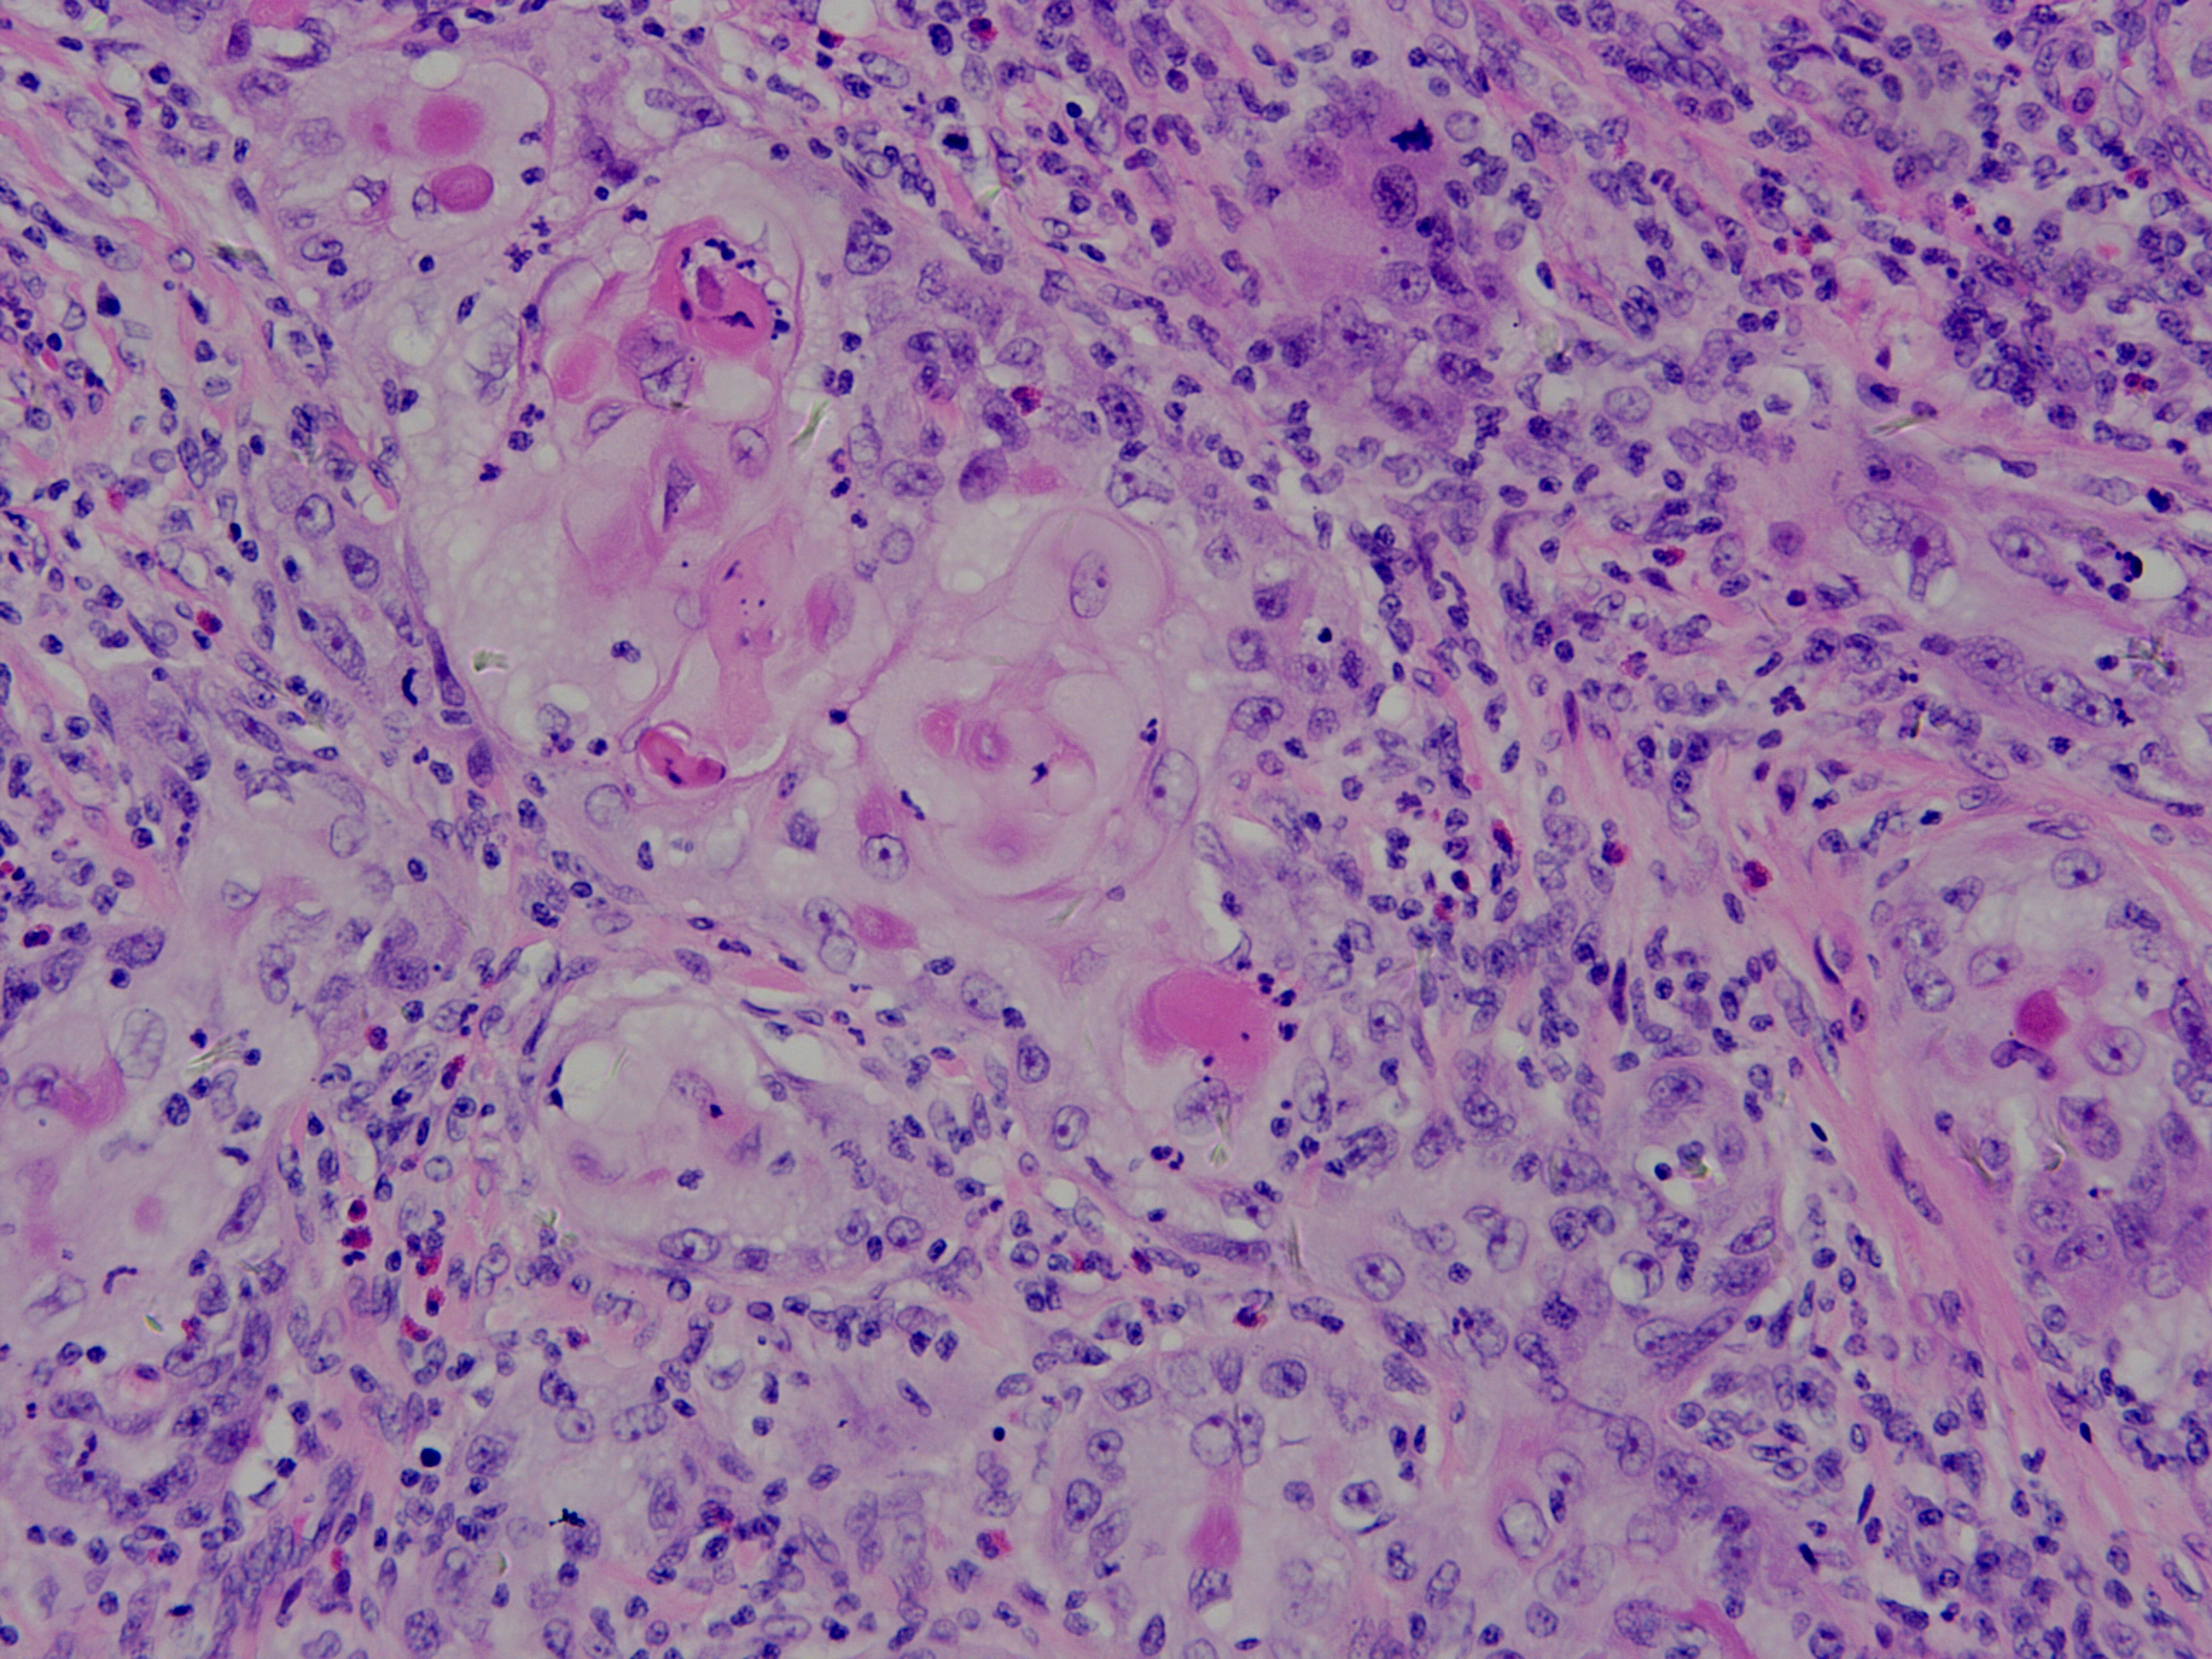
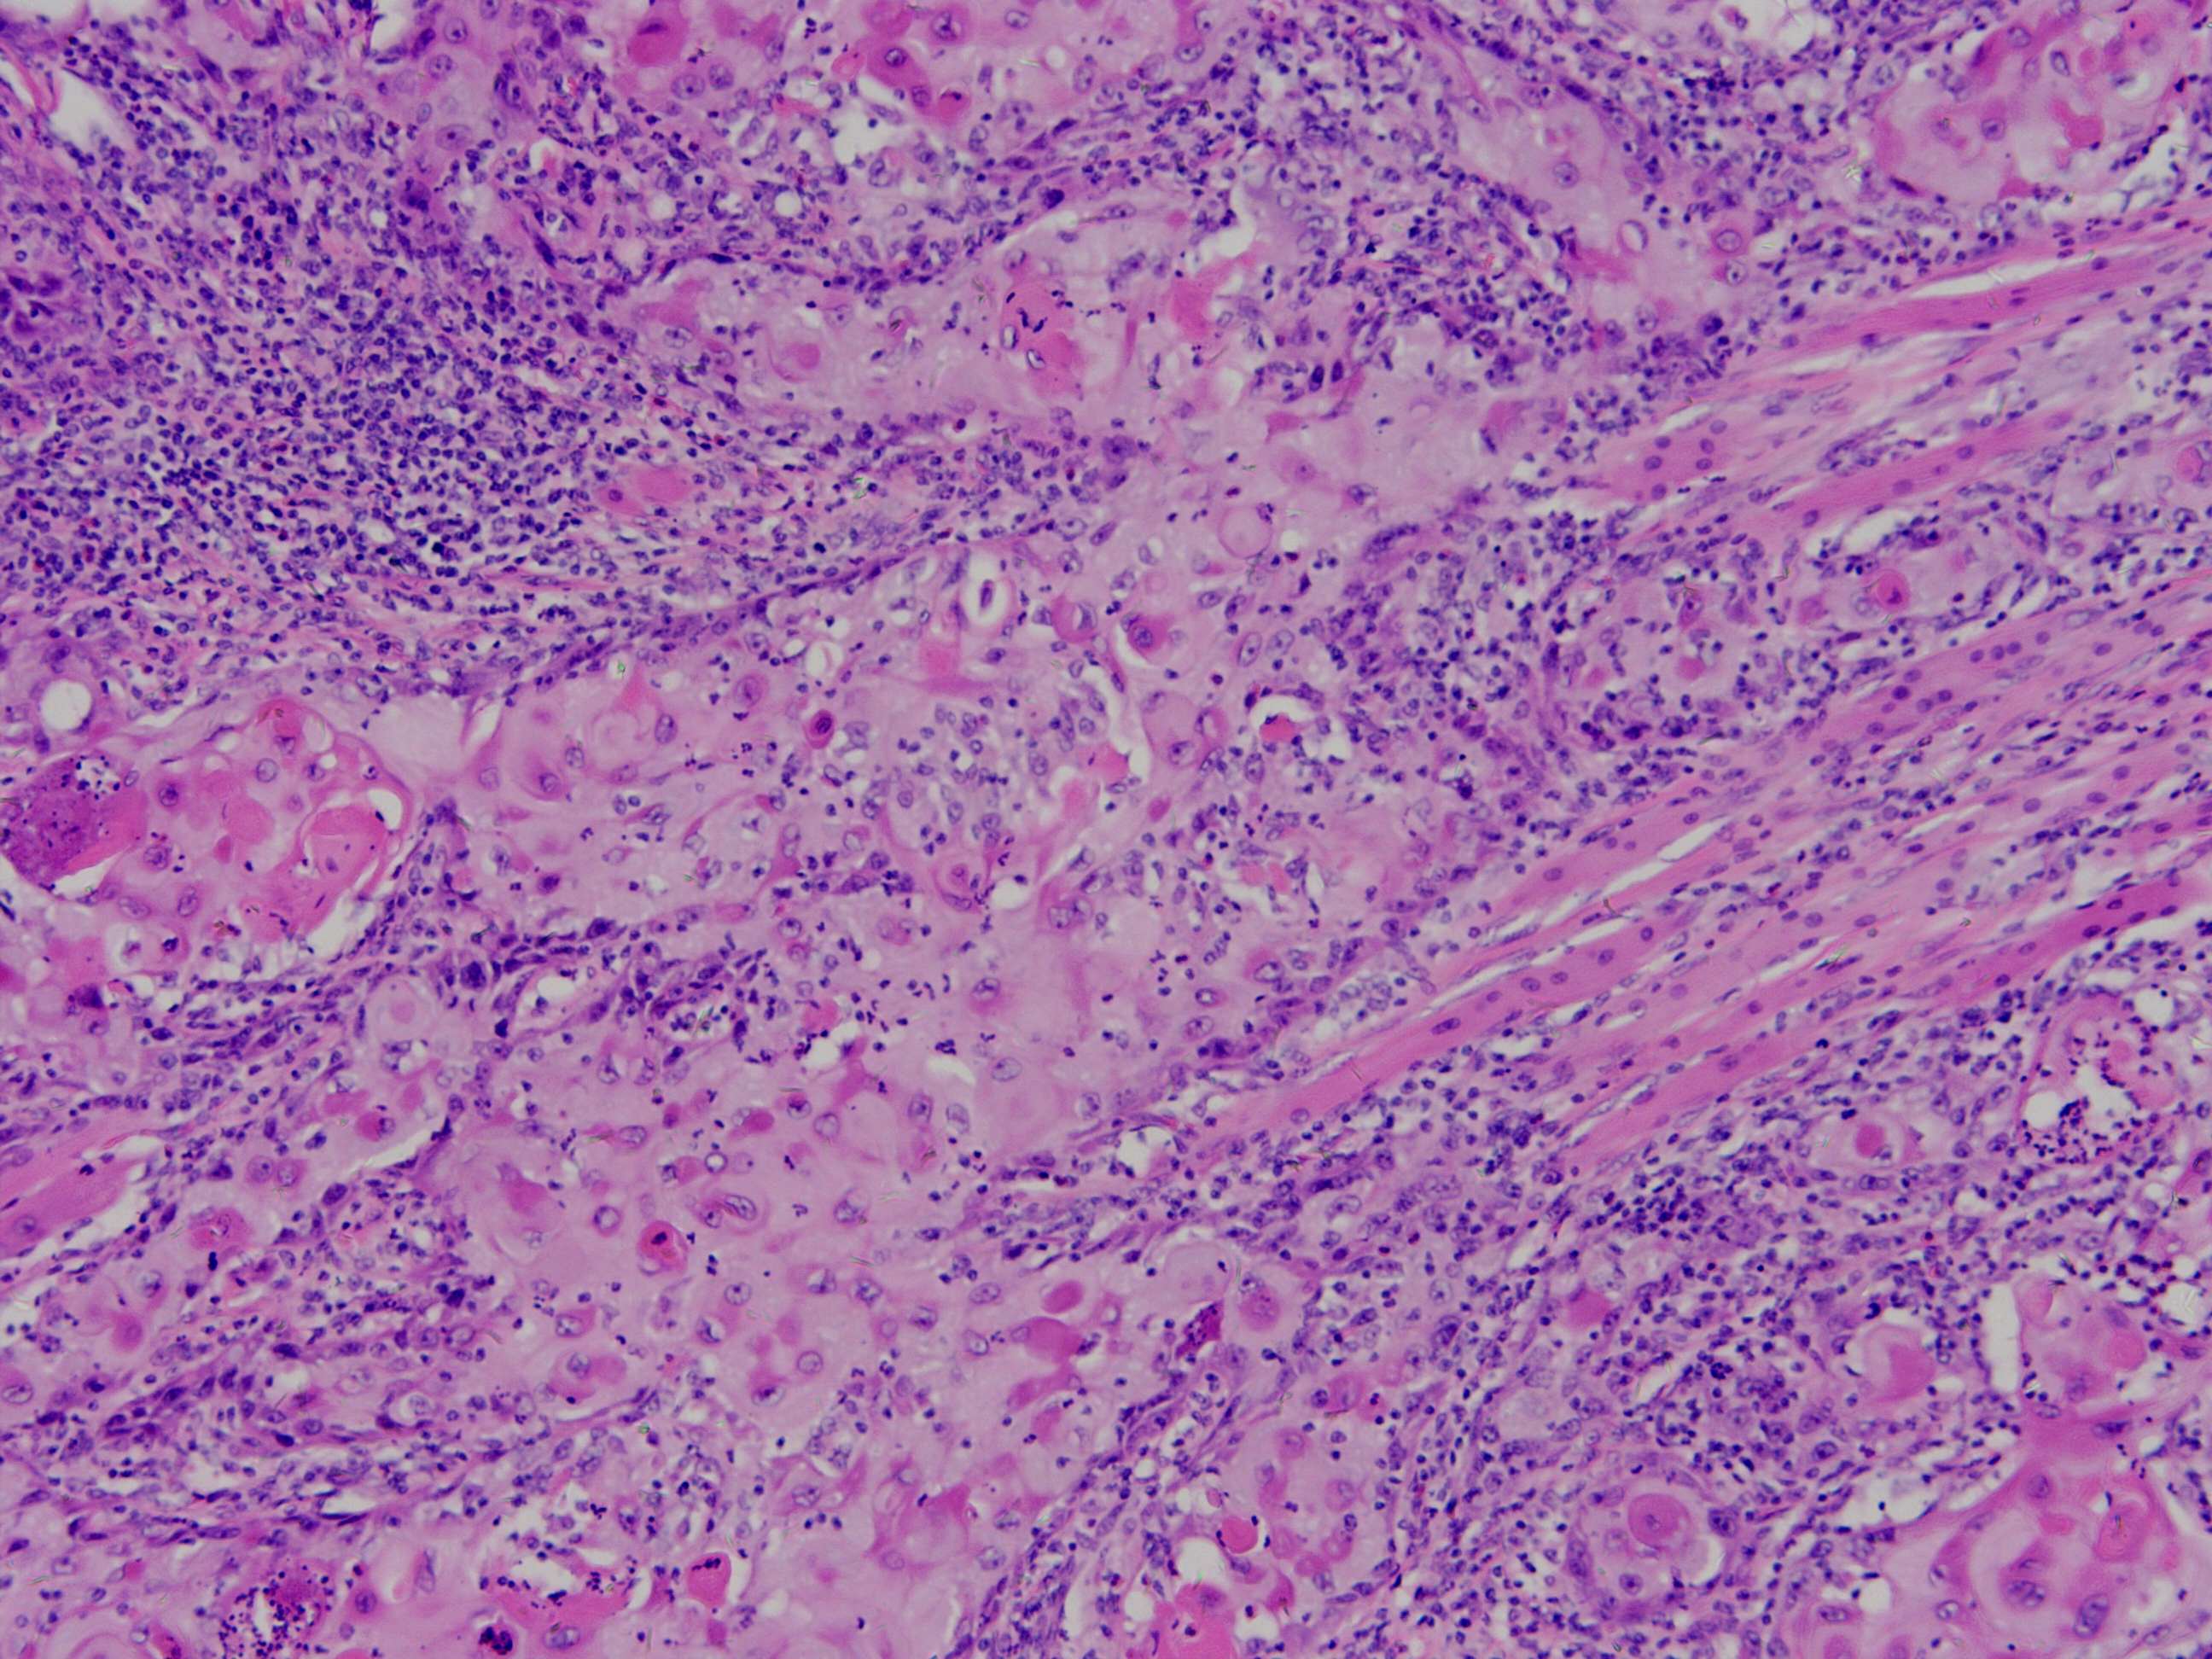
Above: total magnification 100×.
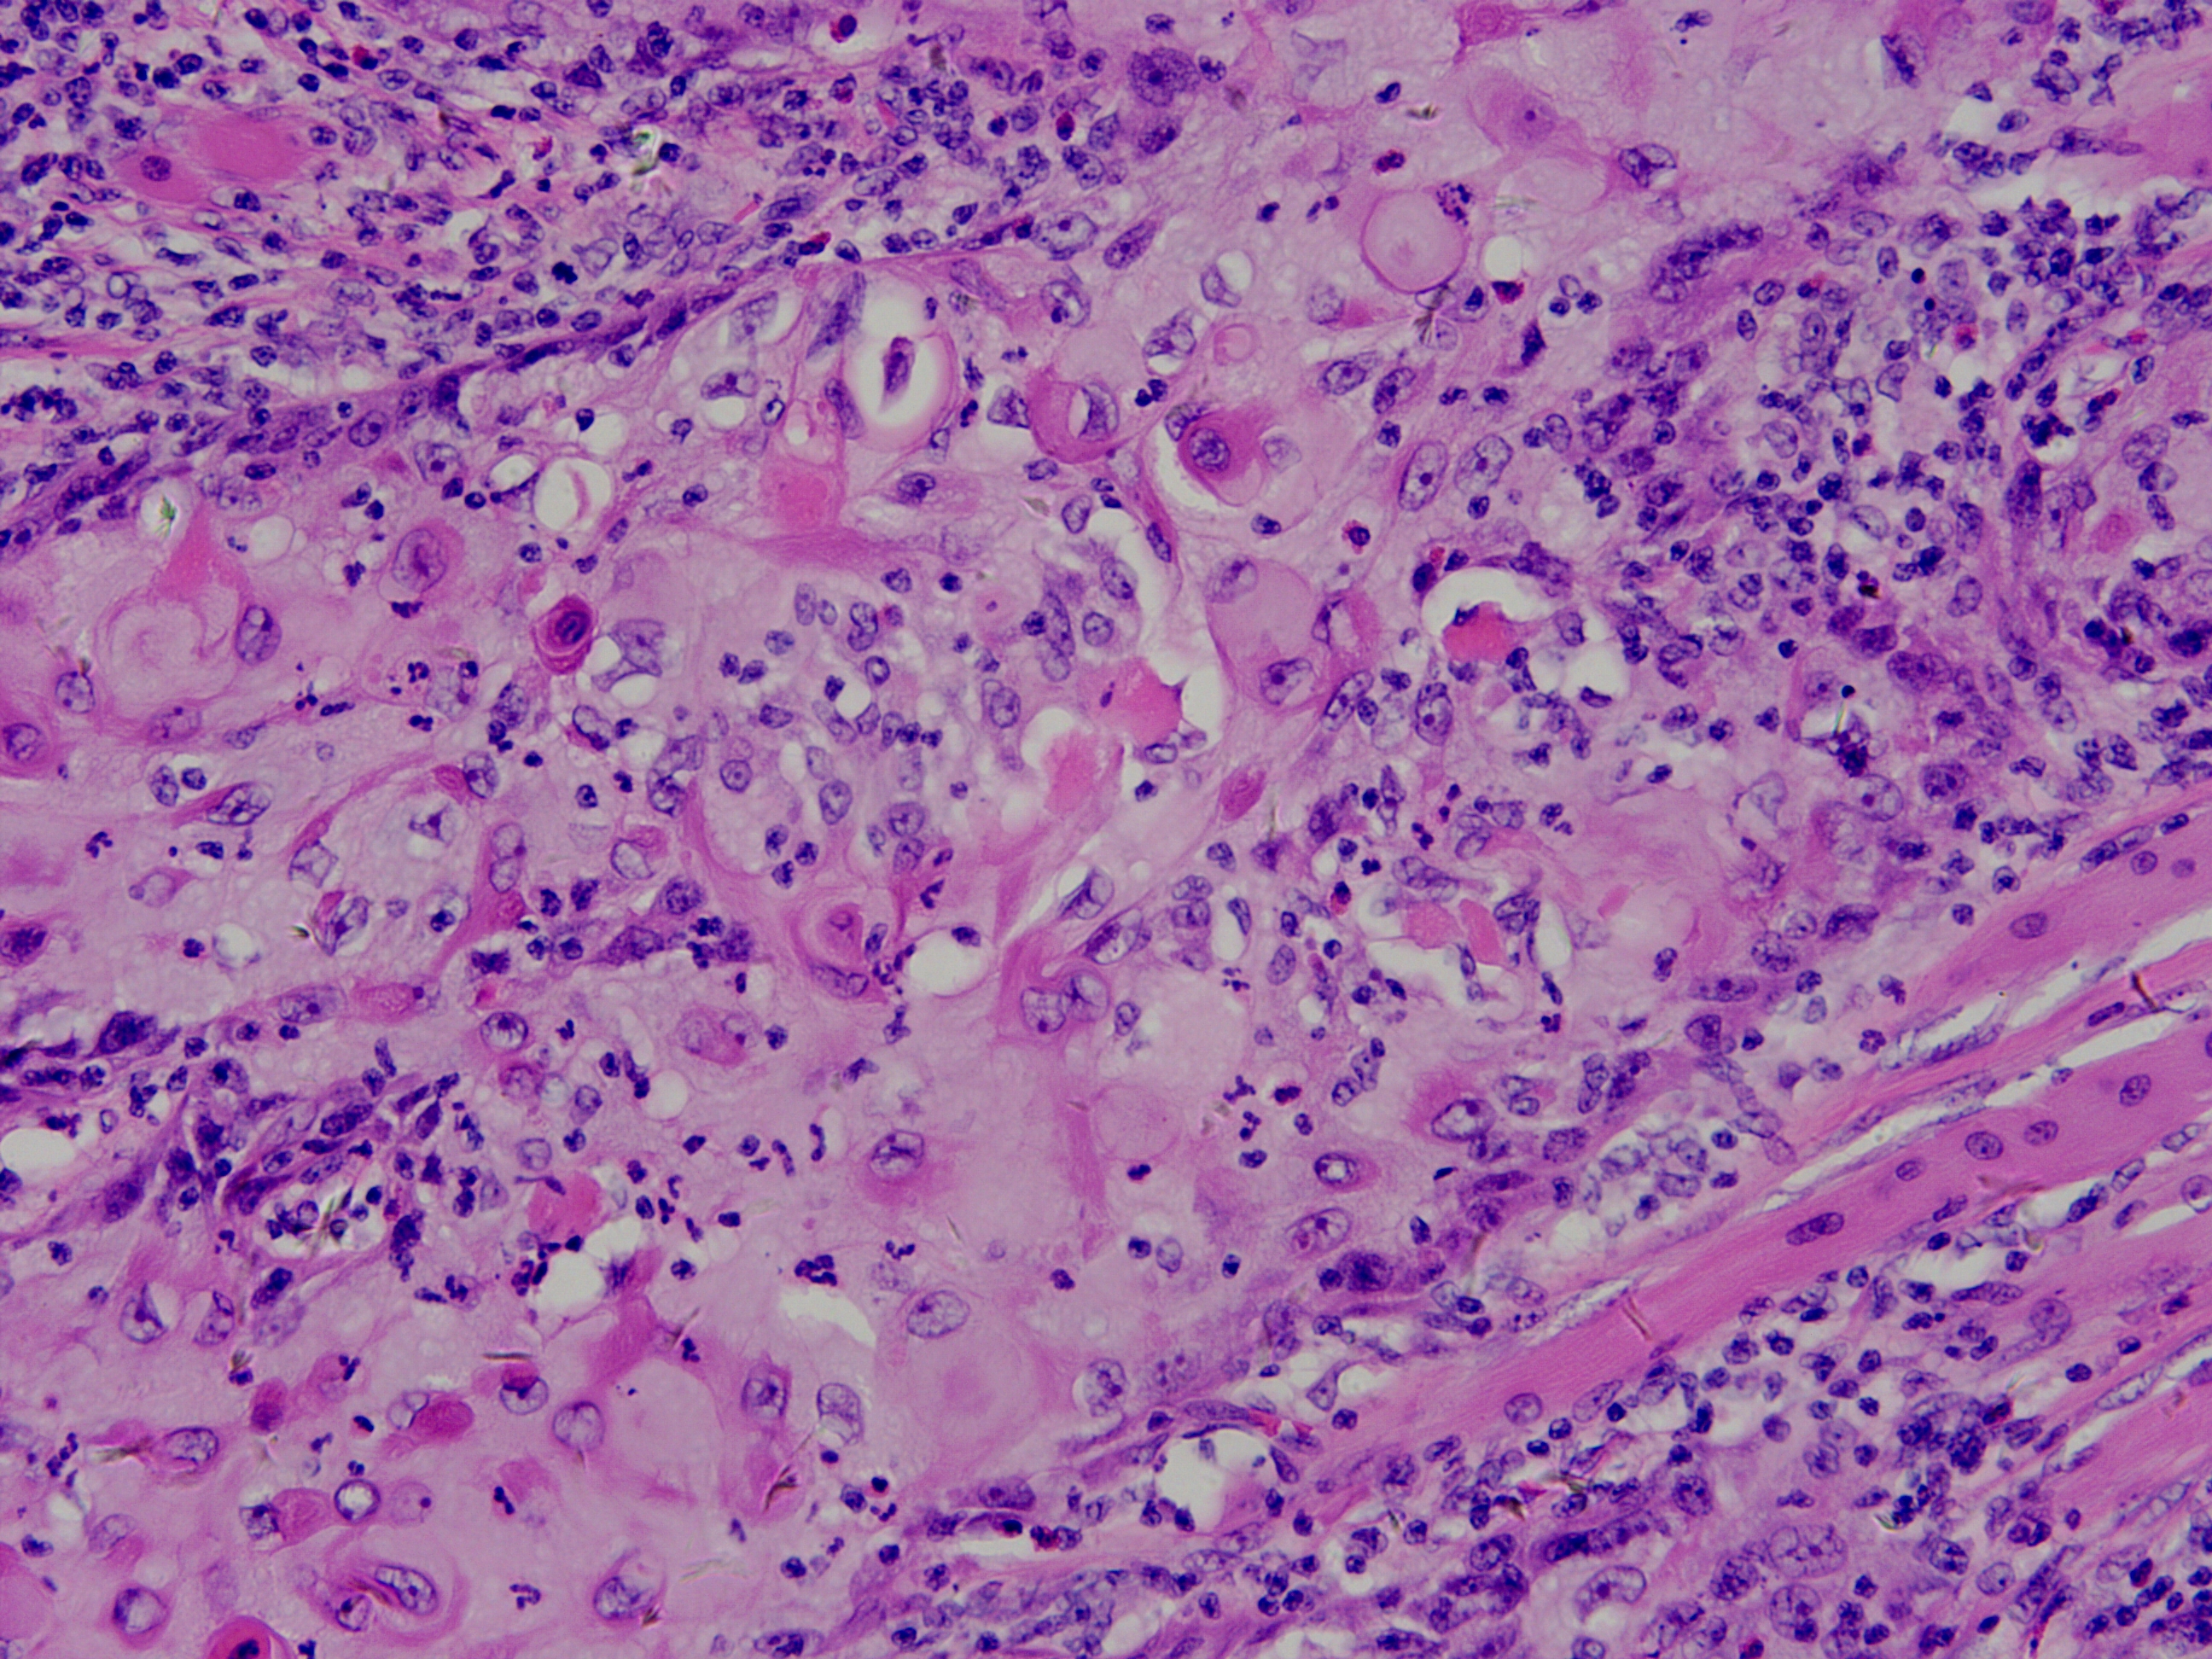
Above: total magnification 200×.
Formalin-fixed, paraffin-embedded tissue from the tongue, stained with H&E; three microscope photos from the tumor core.
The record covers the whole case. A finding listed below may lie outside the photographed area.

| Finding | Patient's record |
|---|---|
| Diagnosis | squamous cell carcinoma |
| Histologic grade | well differentiated |
| Vascular invasion | not noted |
| Perineural invasion | not noted |
| Lymph node metastasis | not noted |
| Resection margin | negative |